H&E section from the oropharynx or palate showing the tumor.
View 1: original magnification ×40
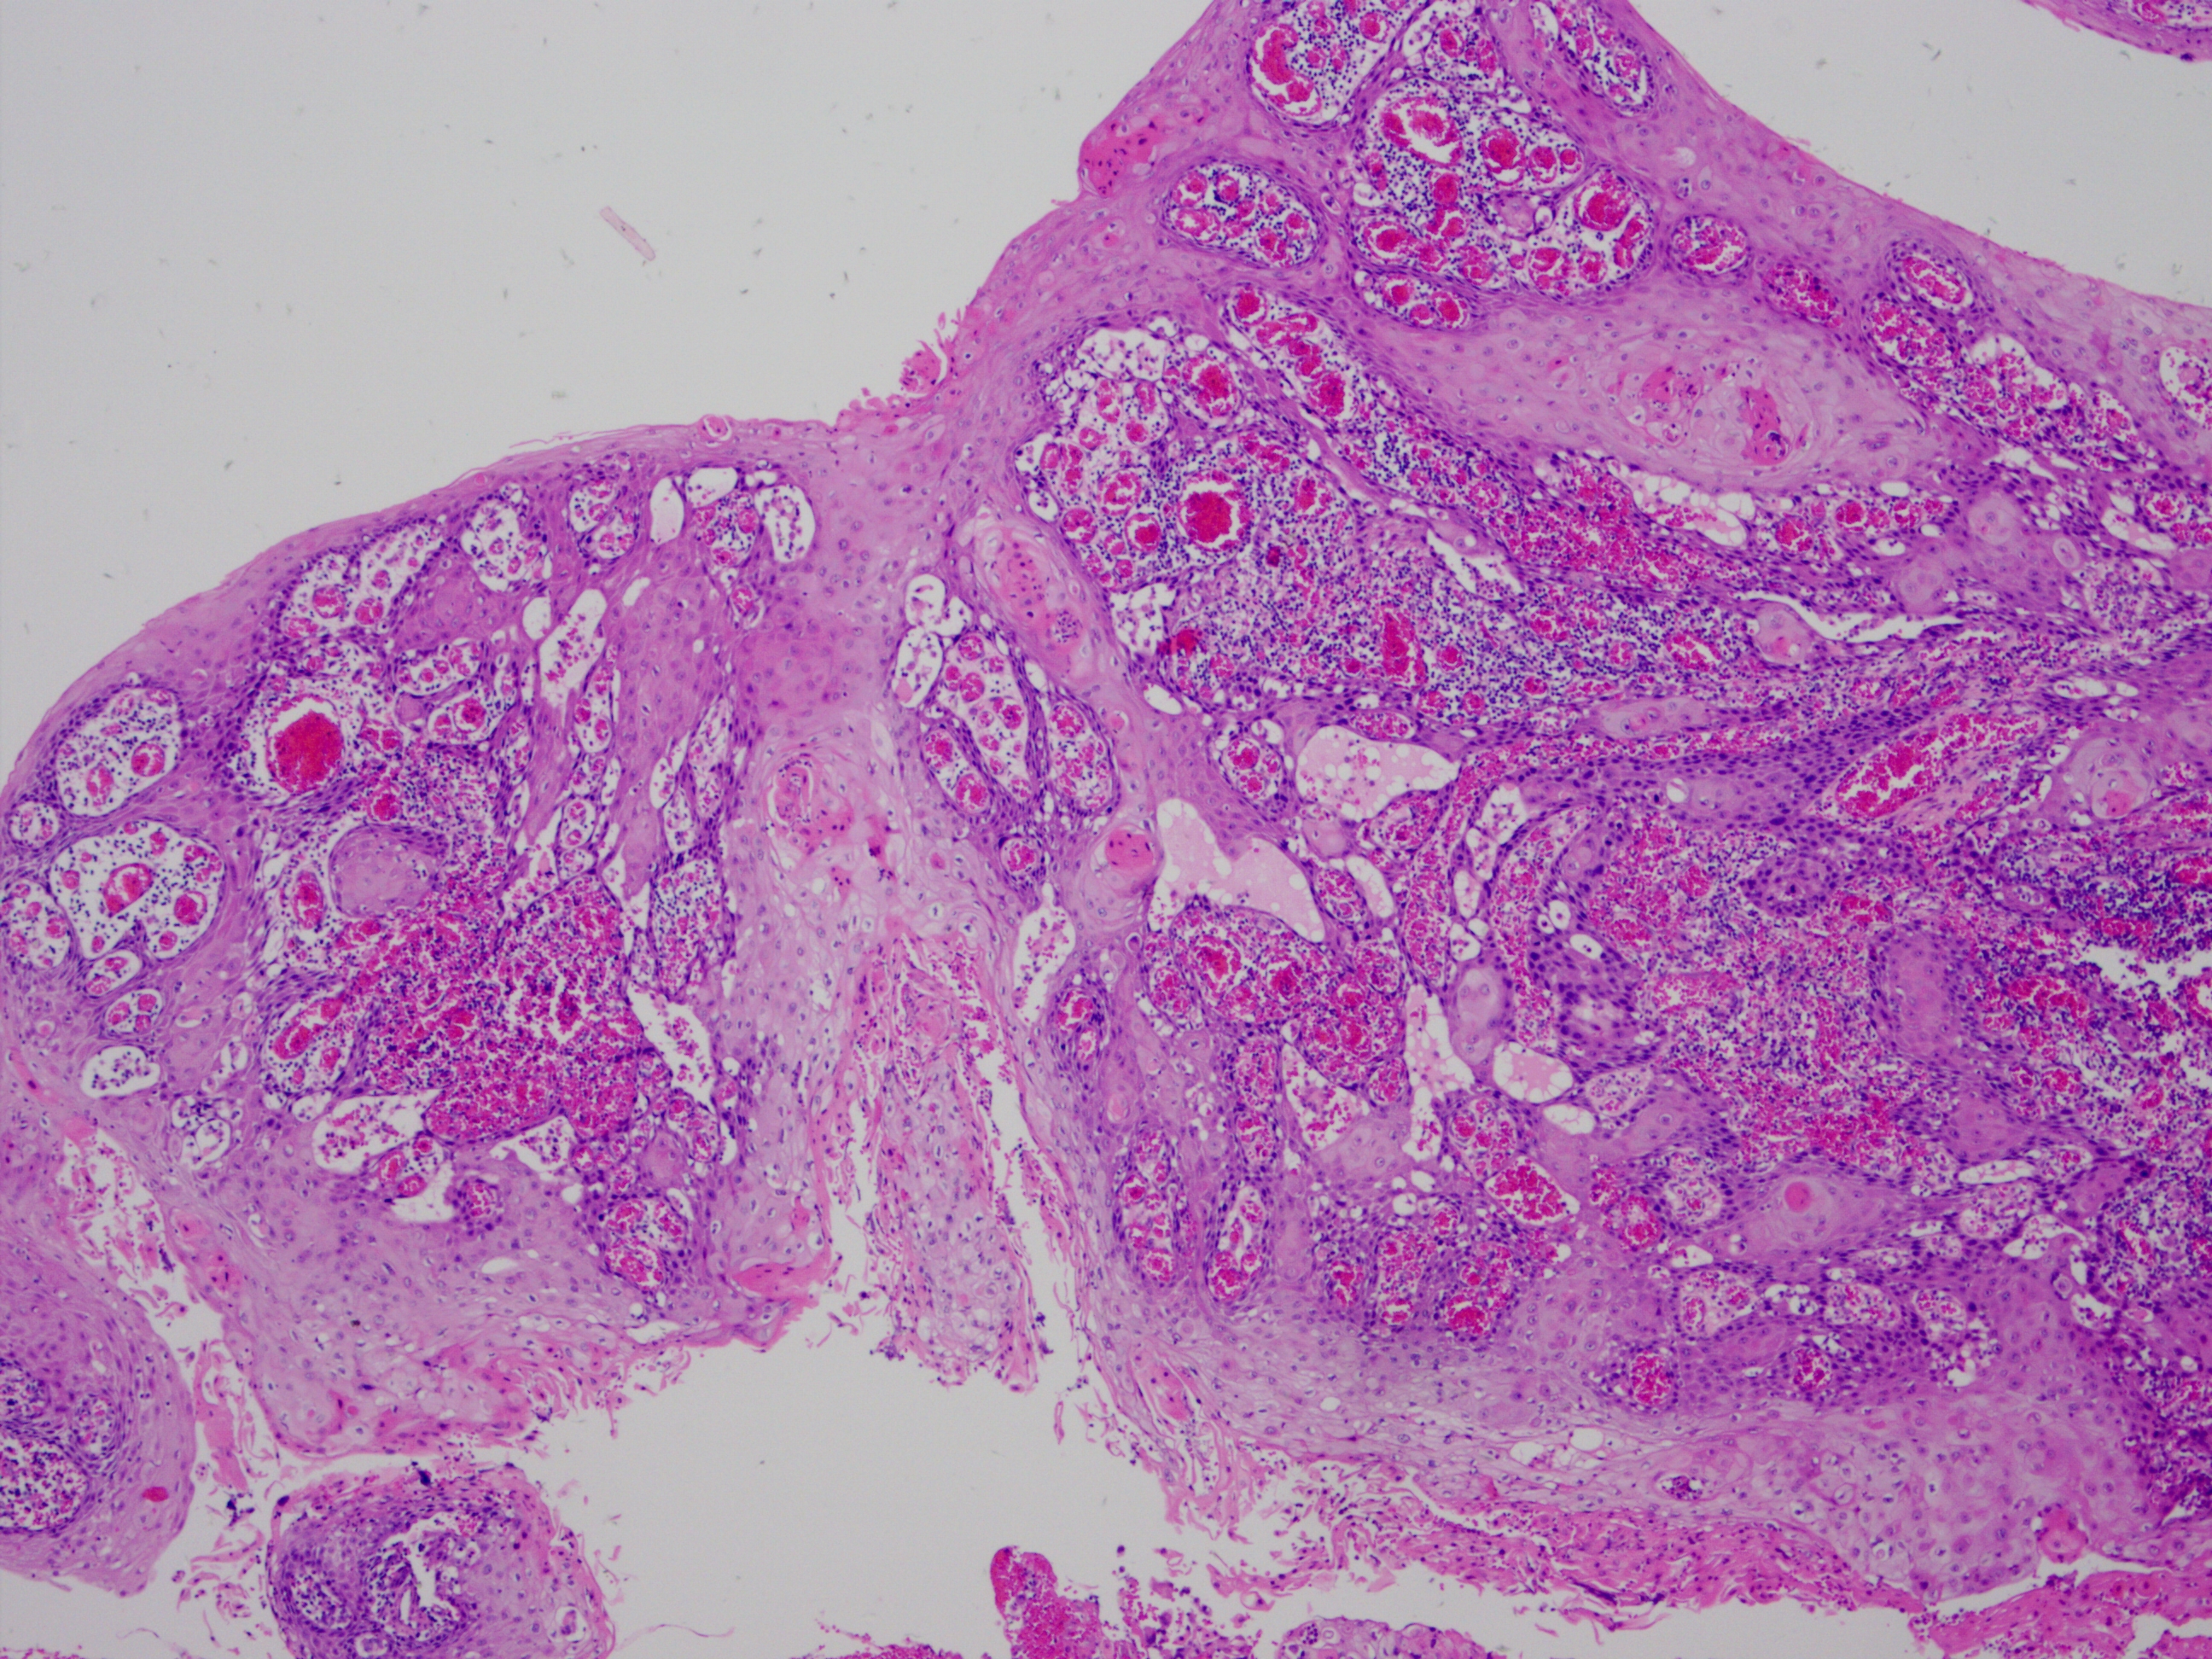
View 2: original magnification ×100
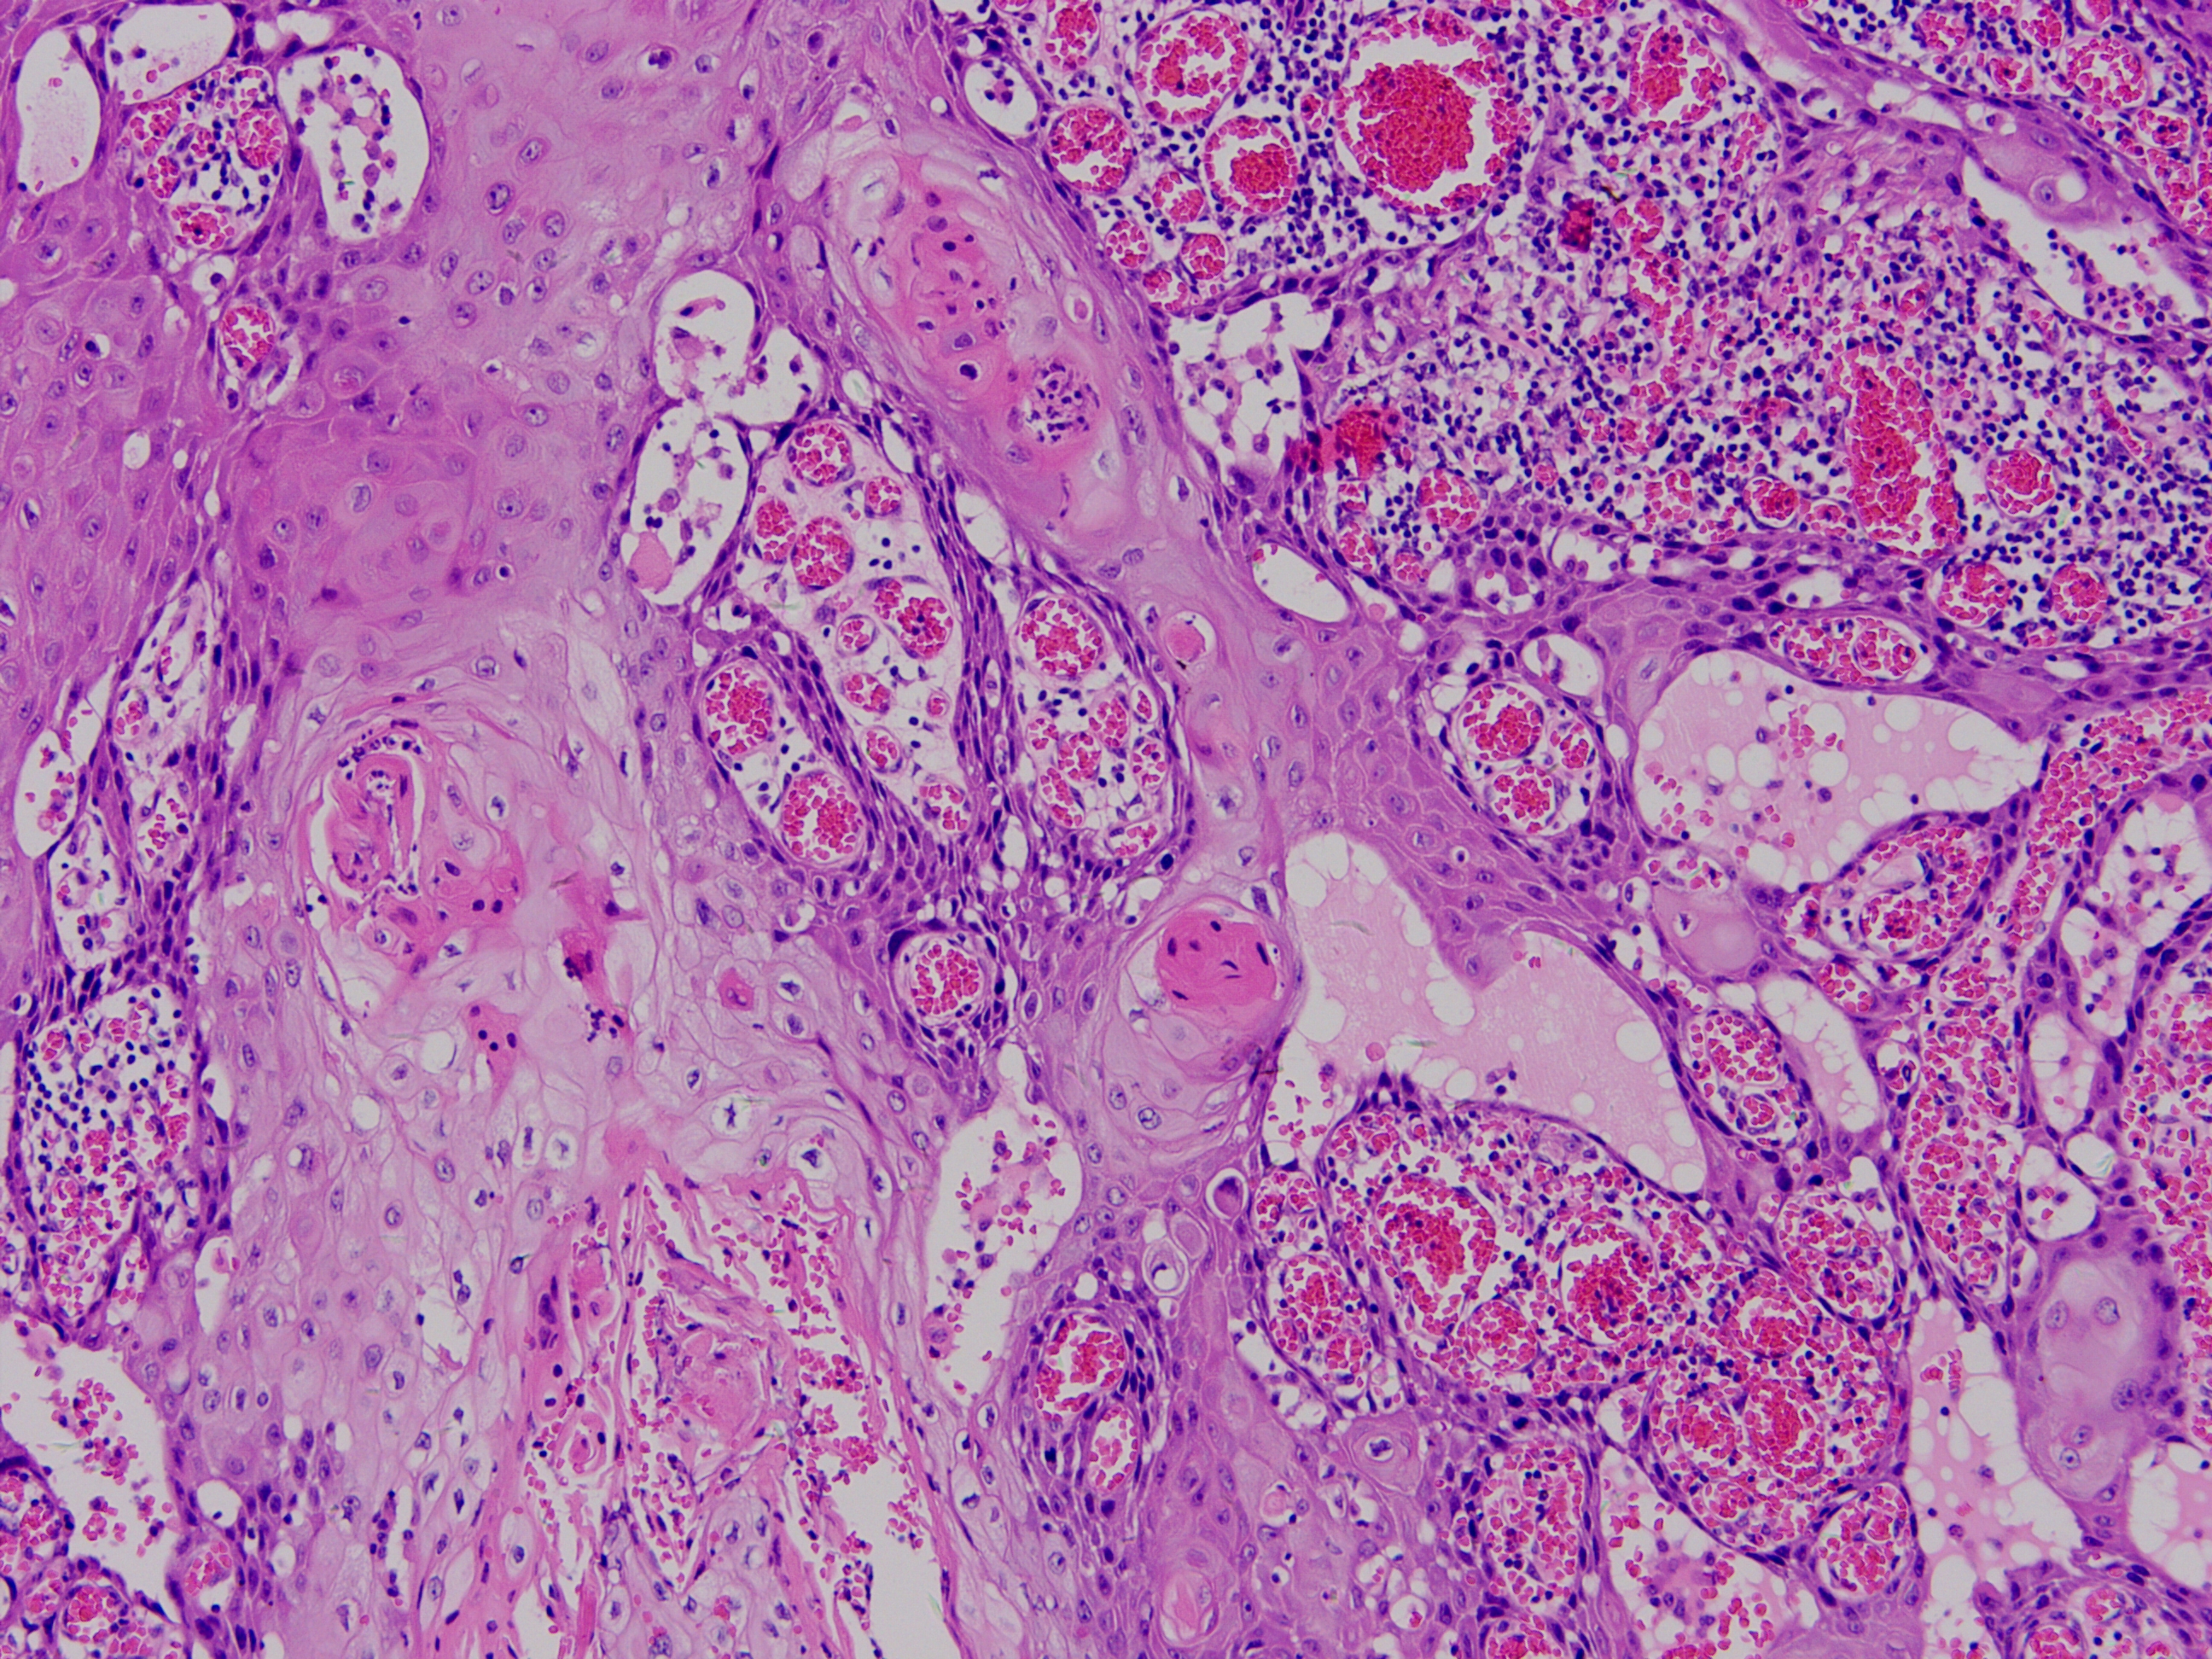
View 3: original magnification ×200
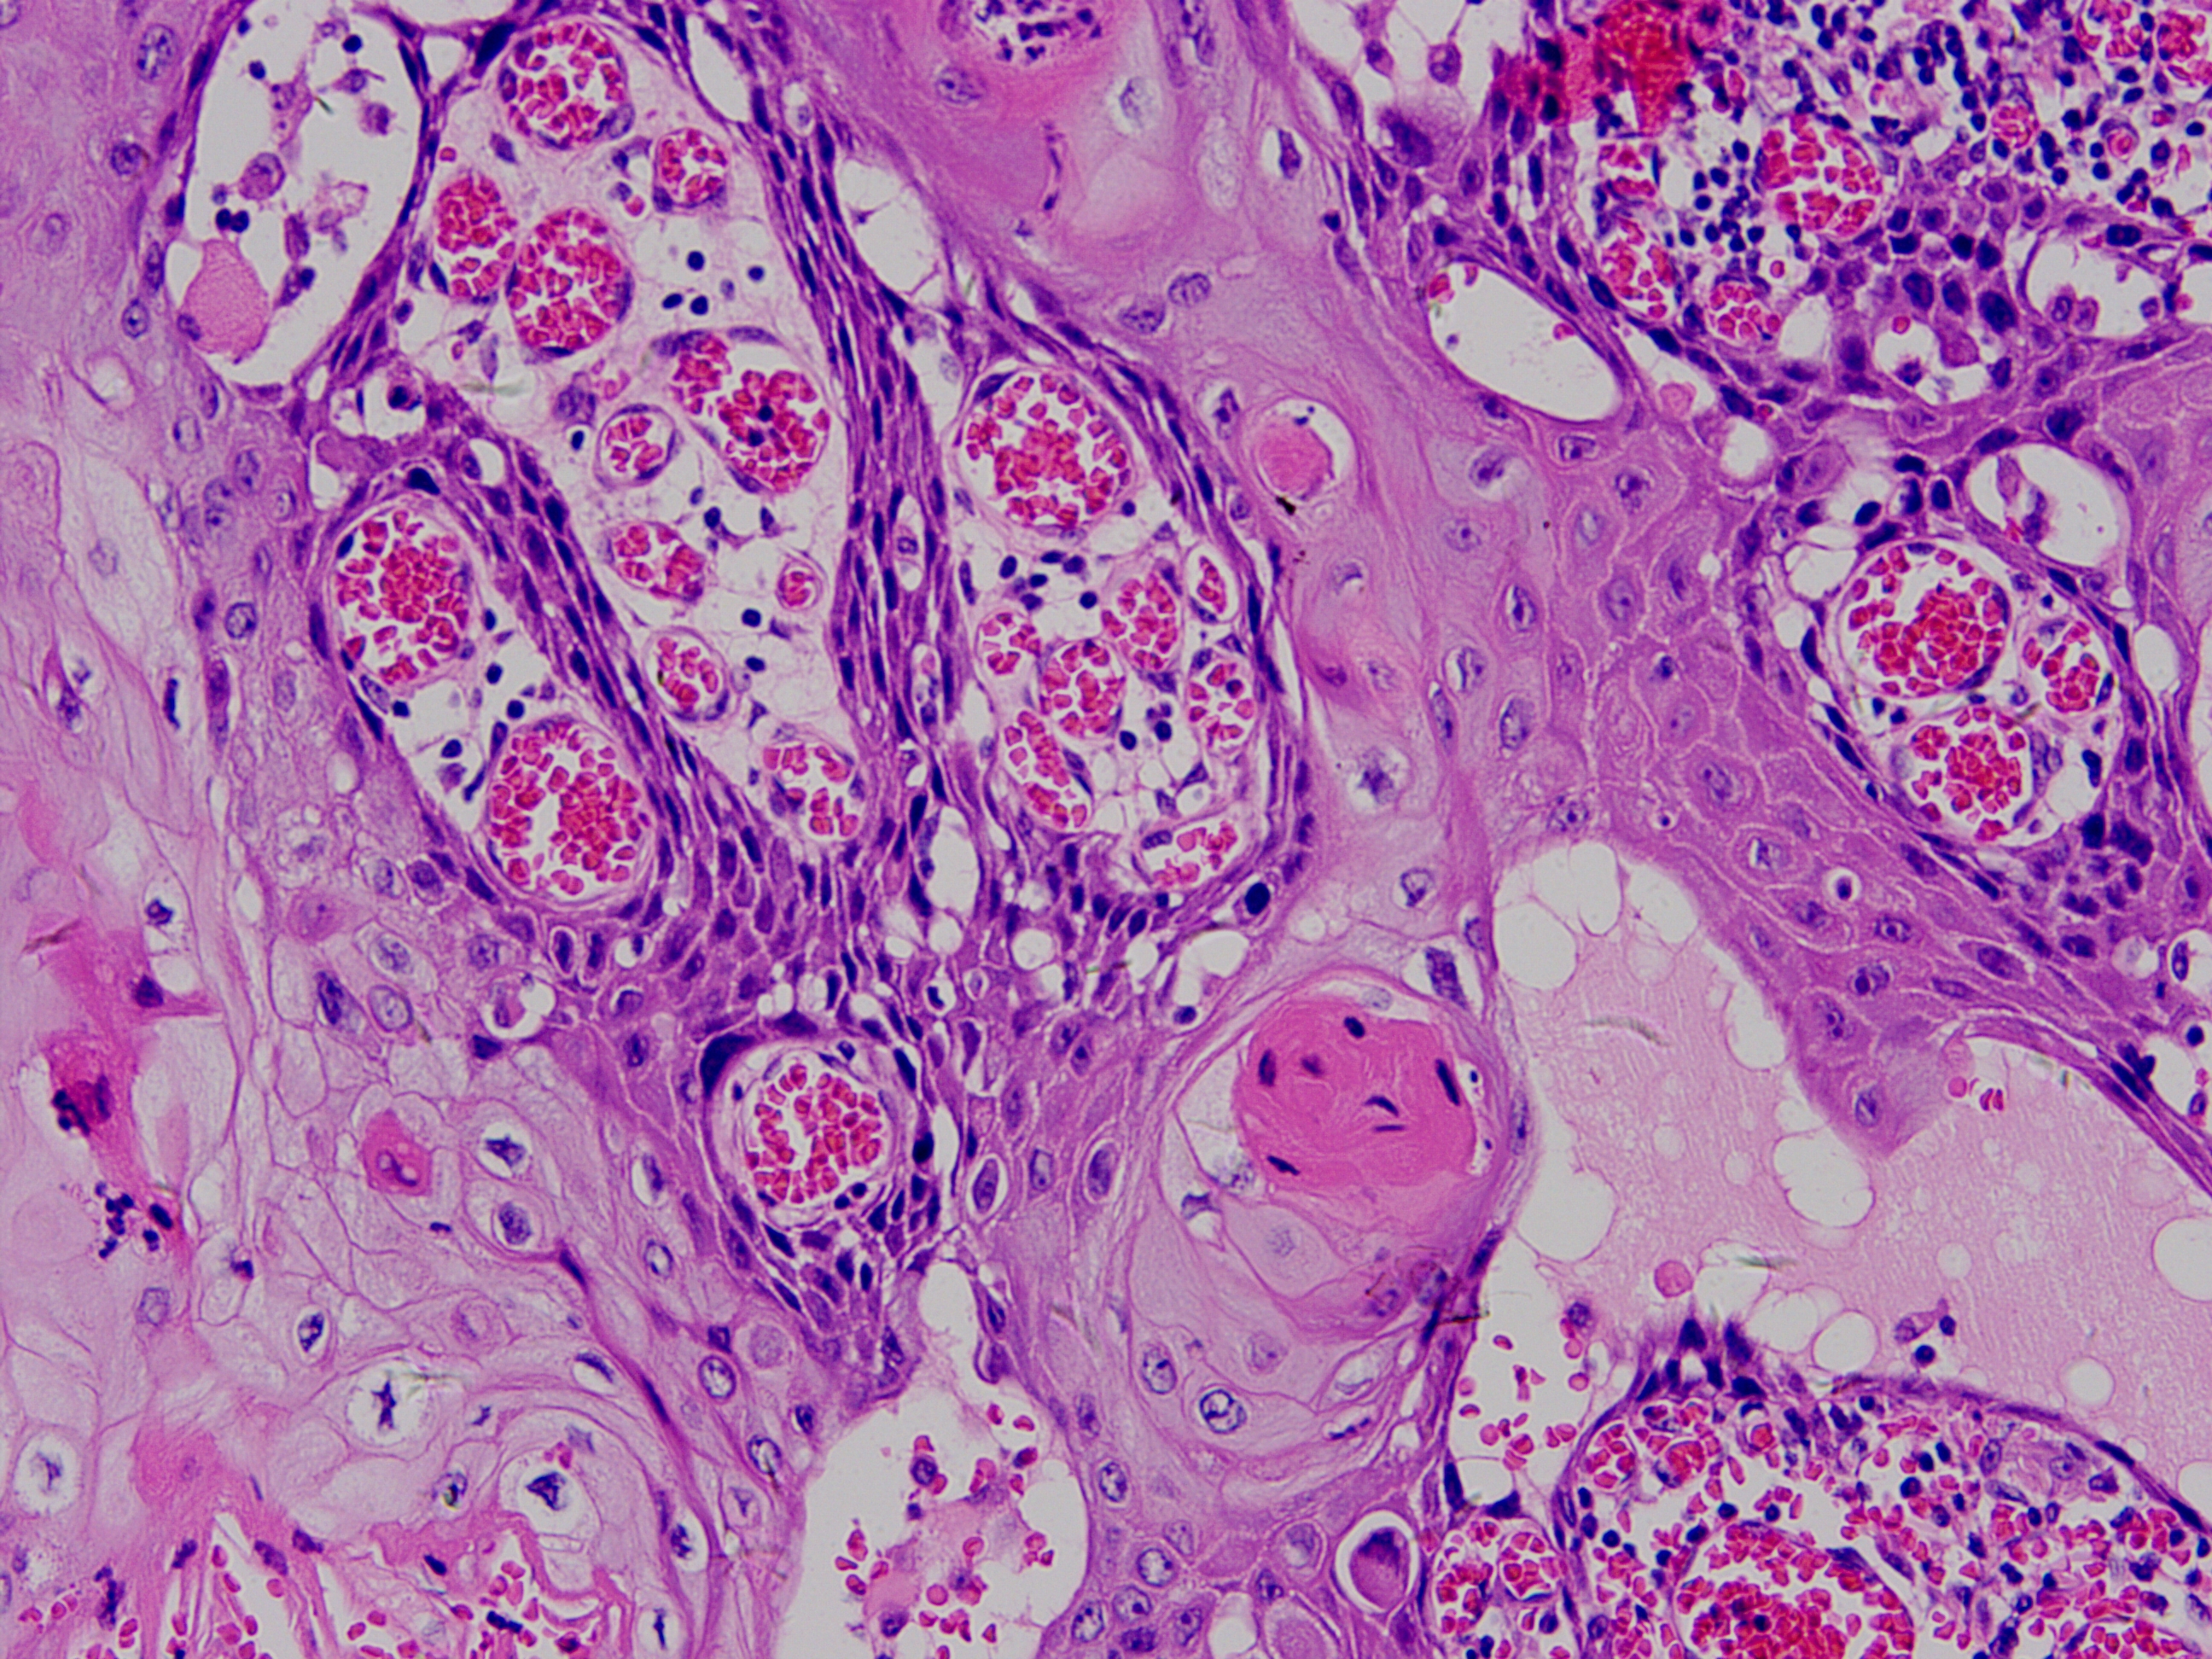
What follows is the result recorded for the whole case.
The recorded diagnosis is squamous cell carcinoma (SCC), well differentiated.